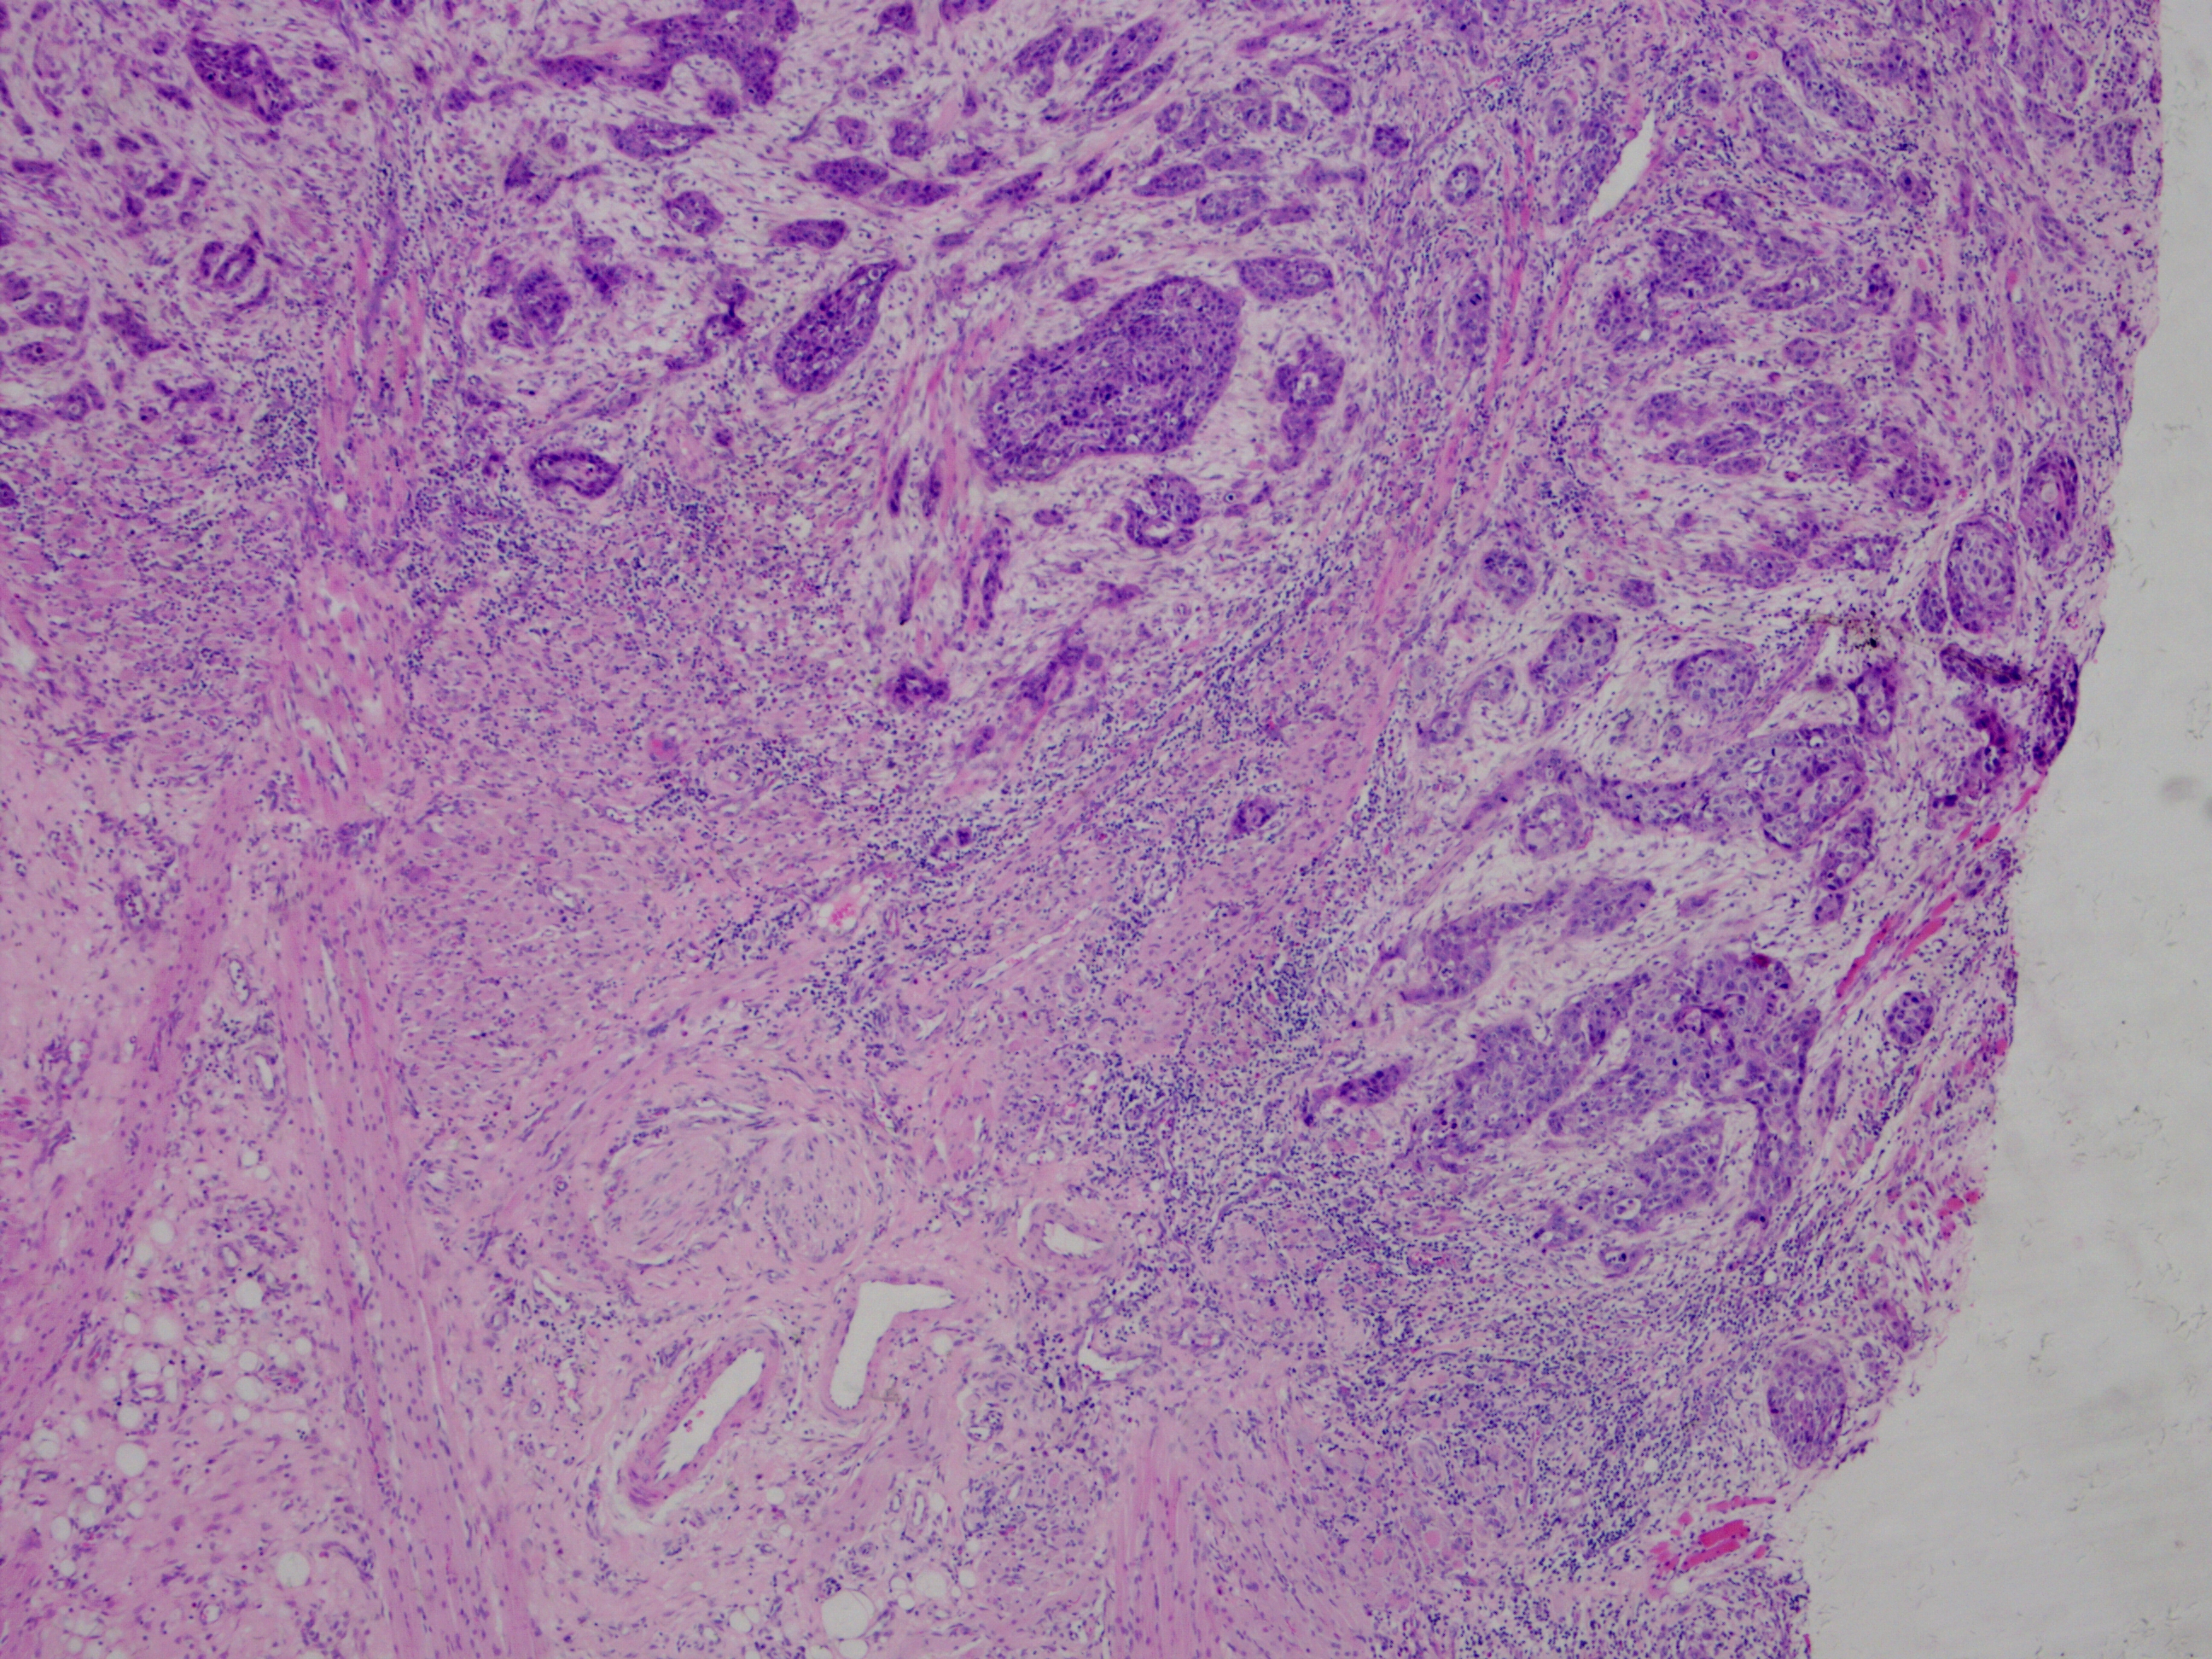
Above: original magnification x40.
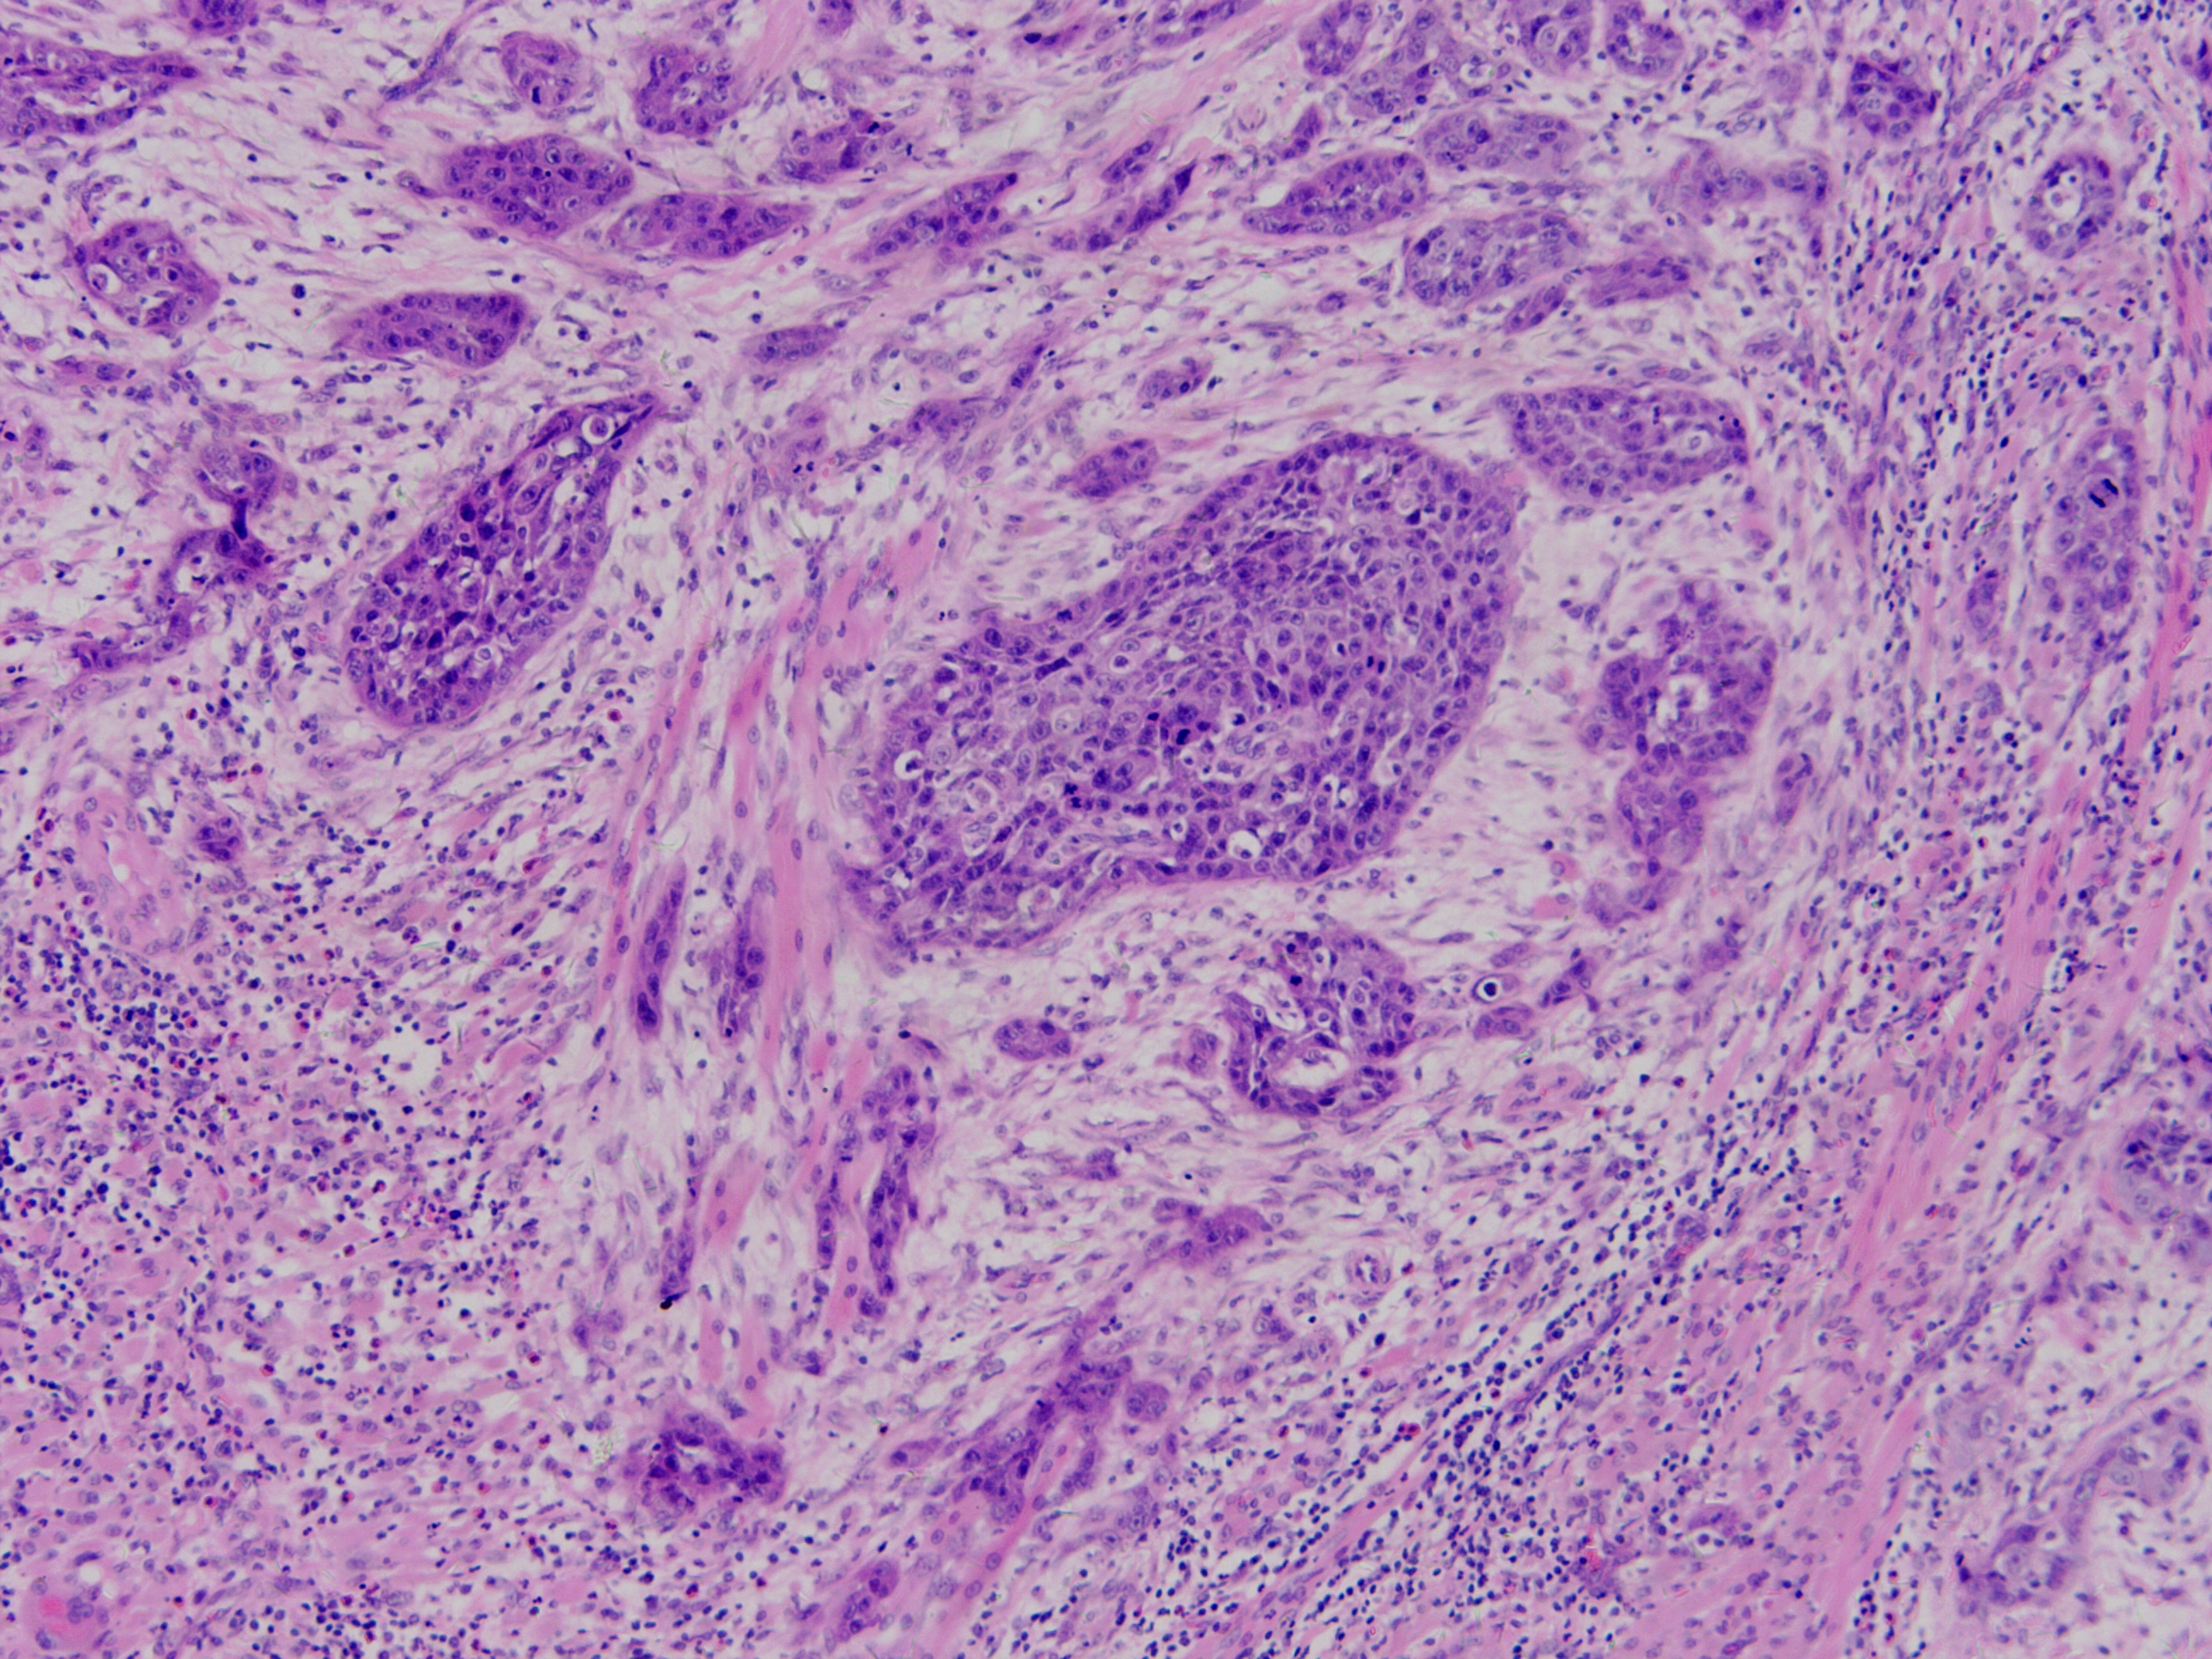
Above: original magnification x100.
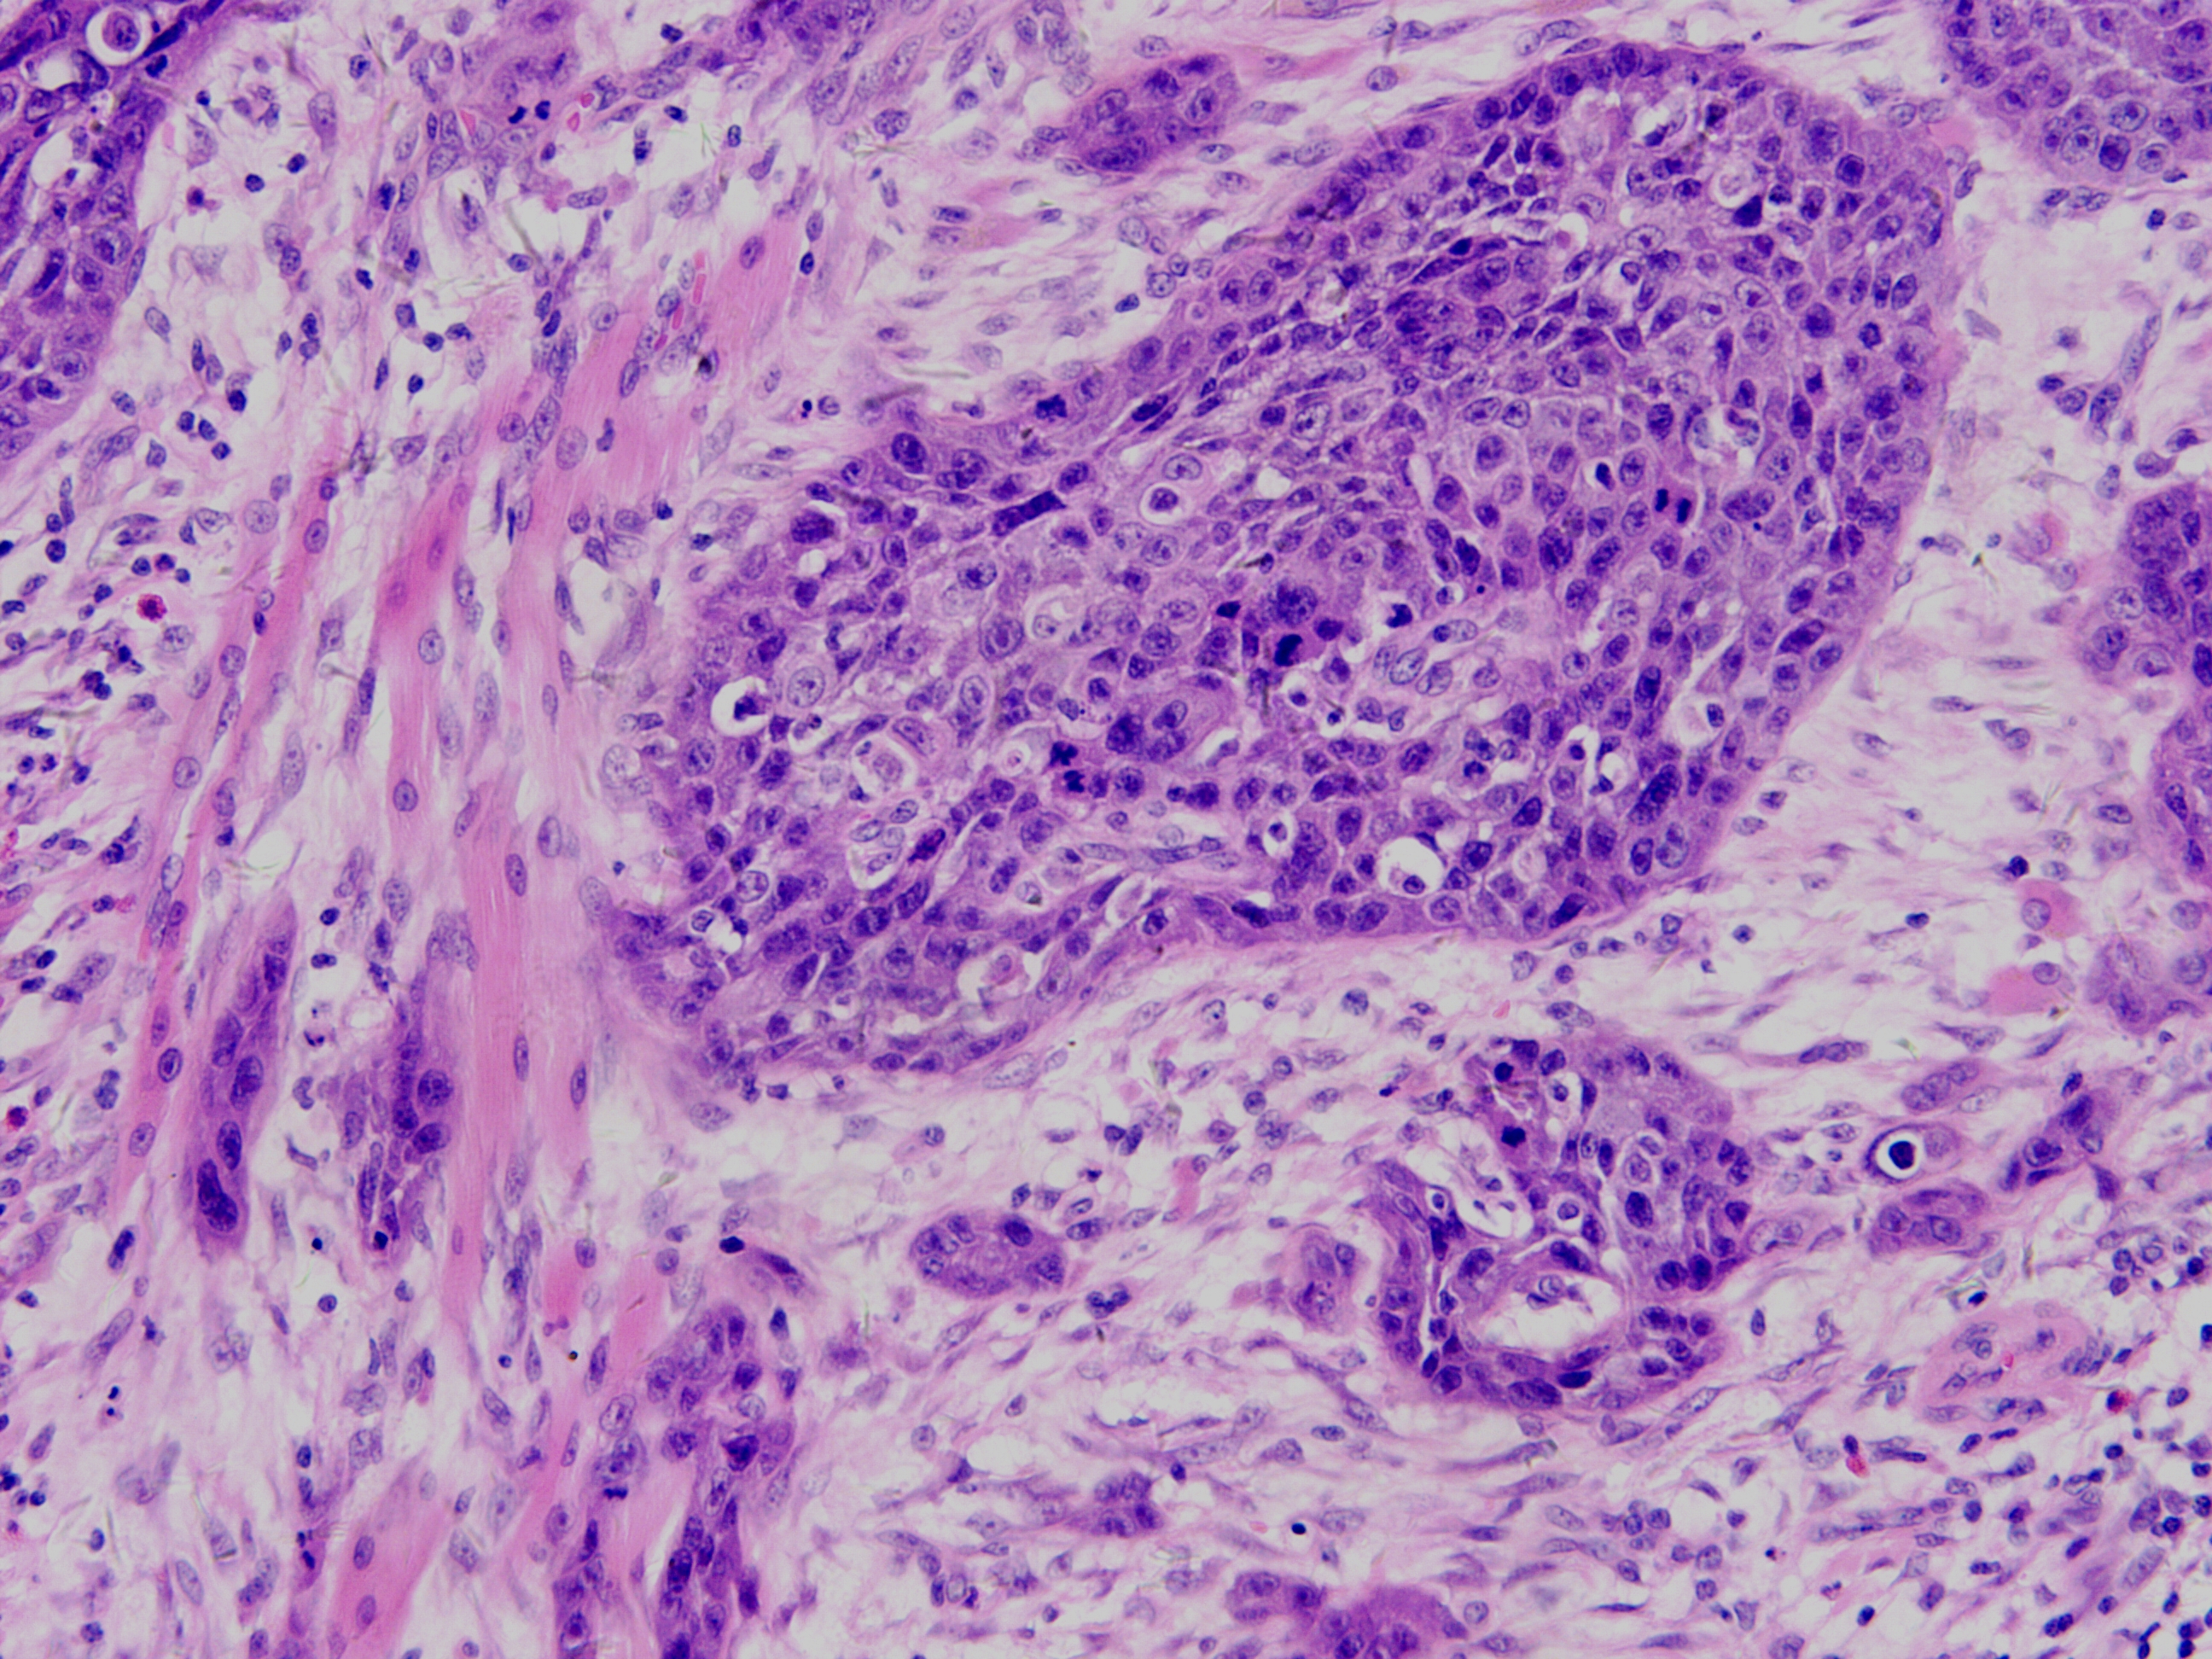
Above: original magnification x200.
H&E section from the mouth or throat showing the center of the lesion.
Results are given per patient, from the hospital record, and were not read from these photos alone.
The diagnosis is squamous cell carcinoma, poorly differentiated. Recorded findings include regional lymph node metastasis. There is no record of vascular invasion or perineural invasion. The surgical margin was recorded as negative.